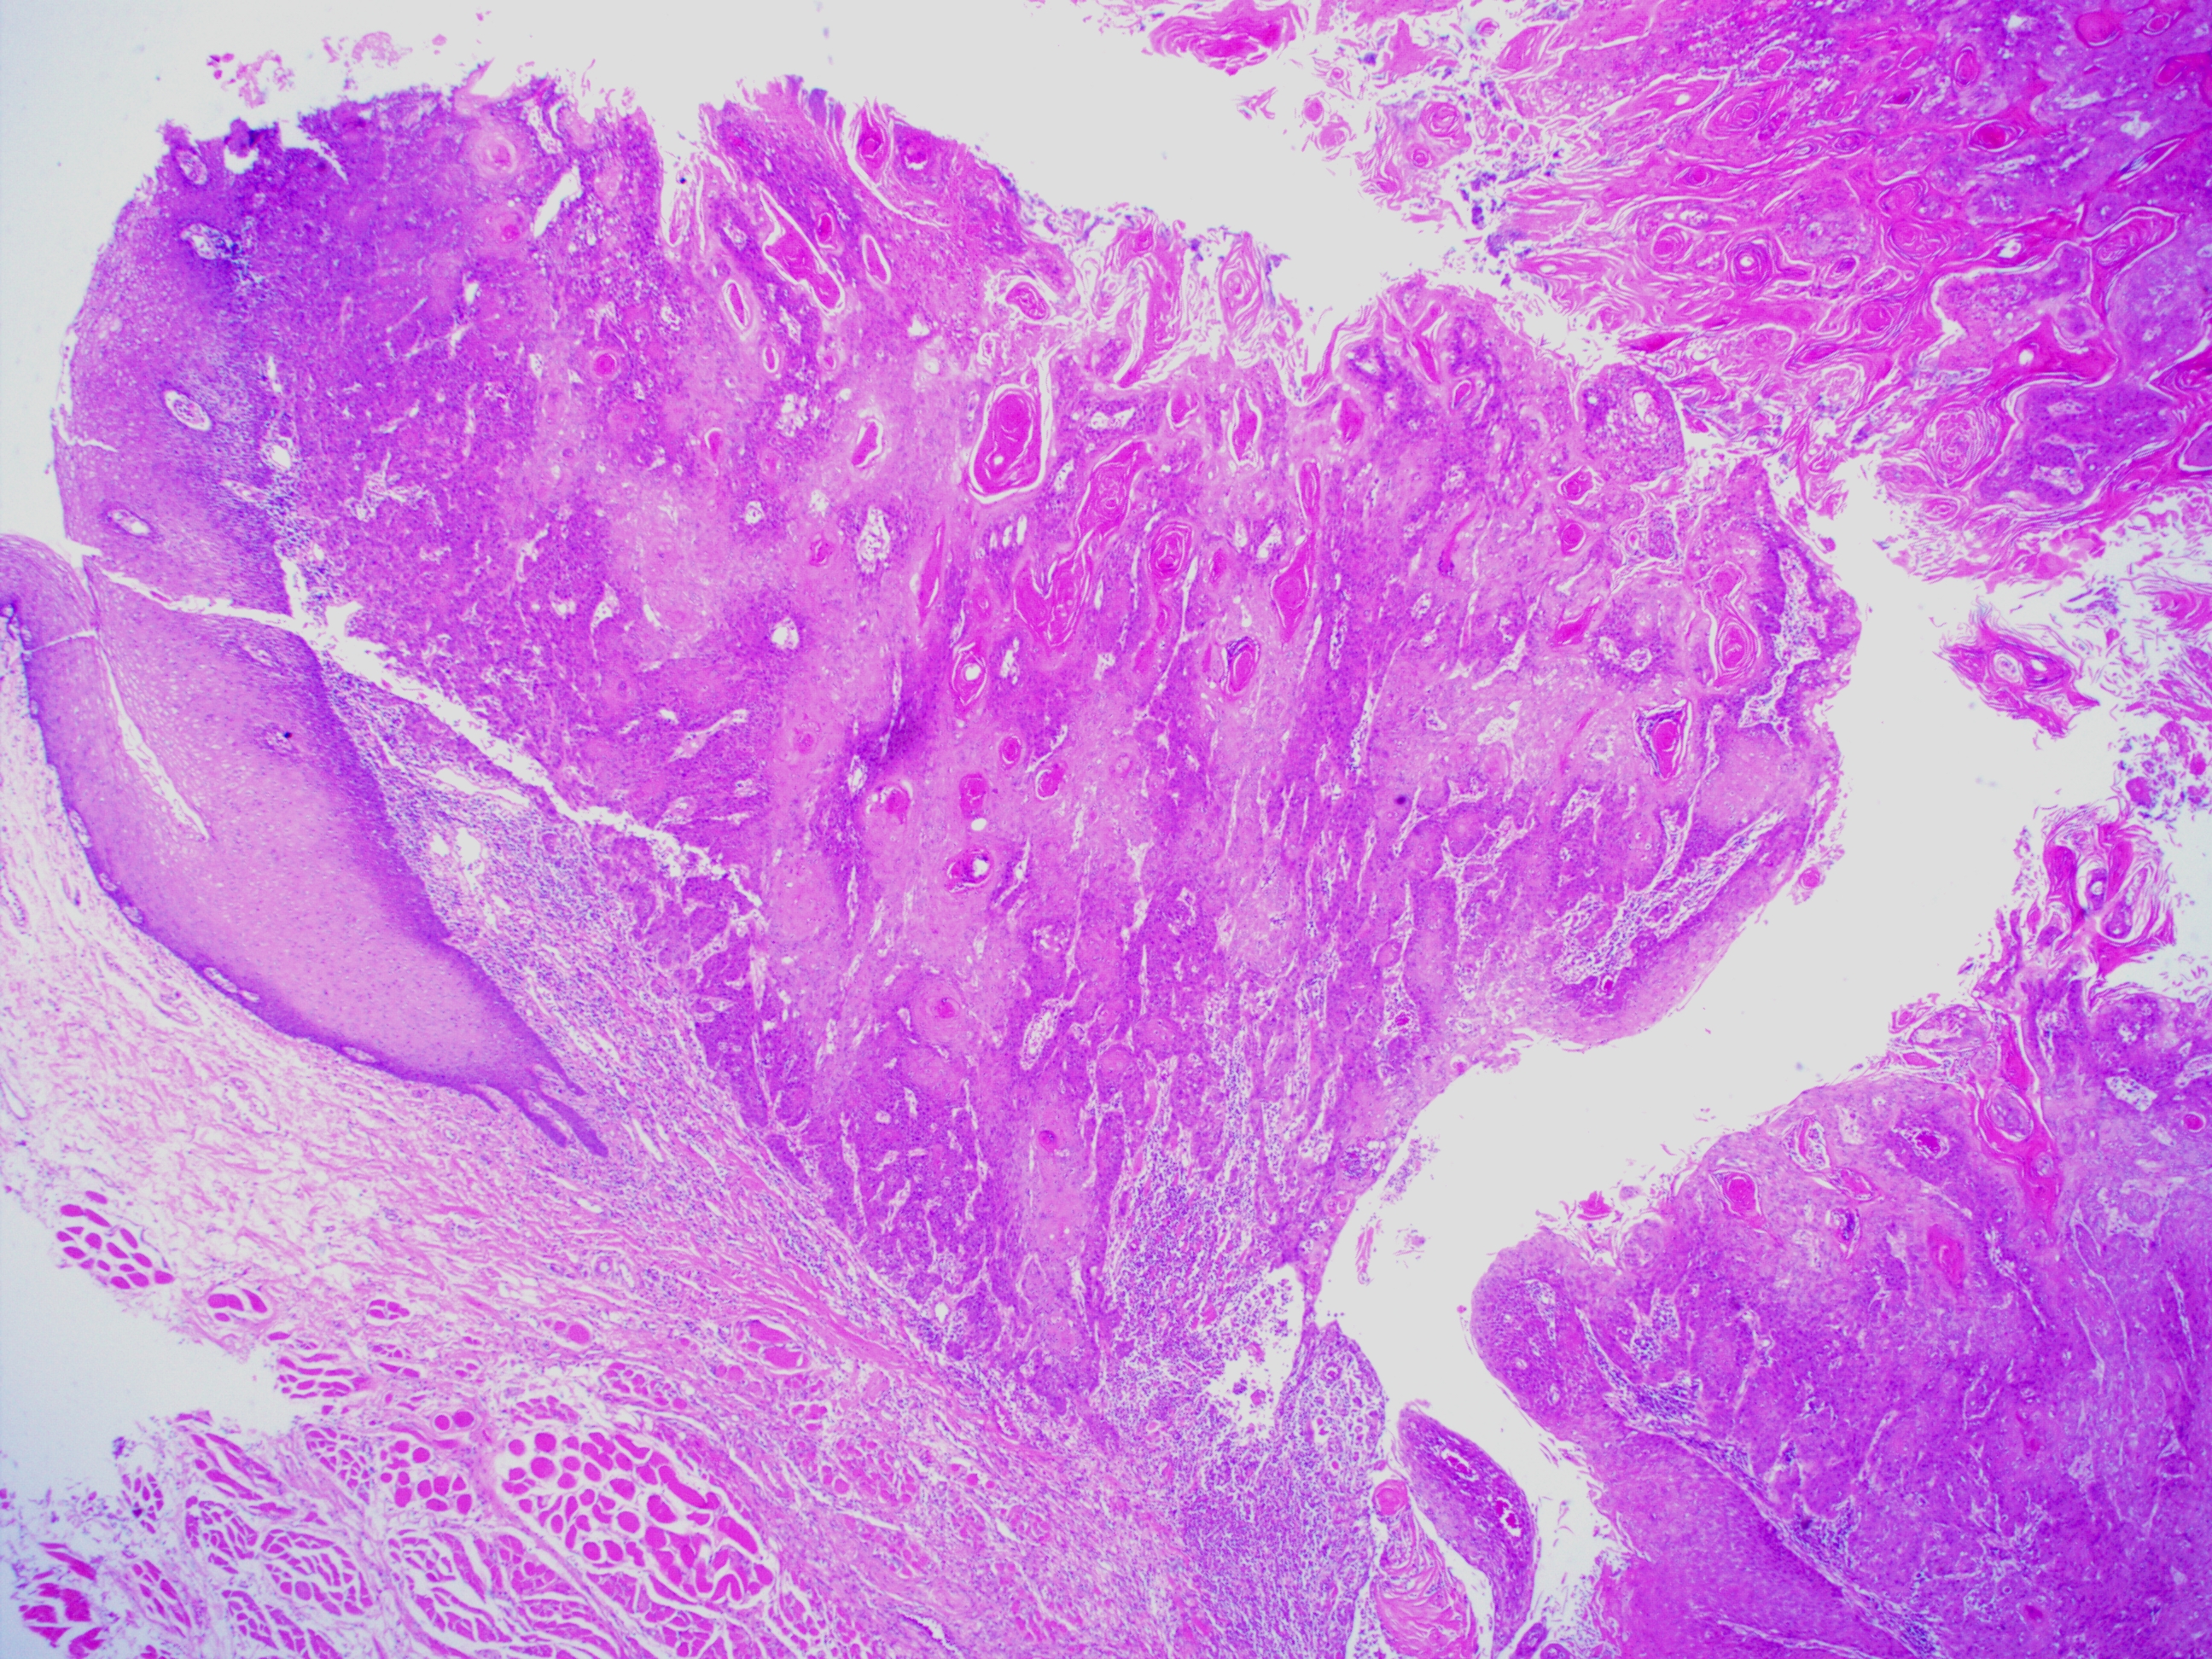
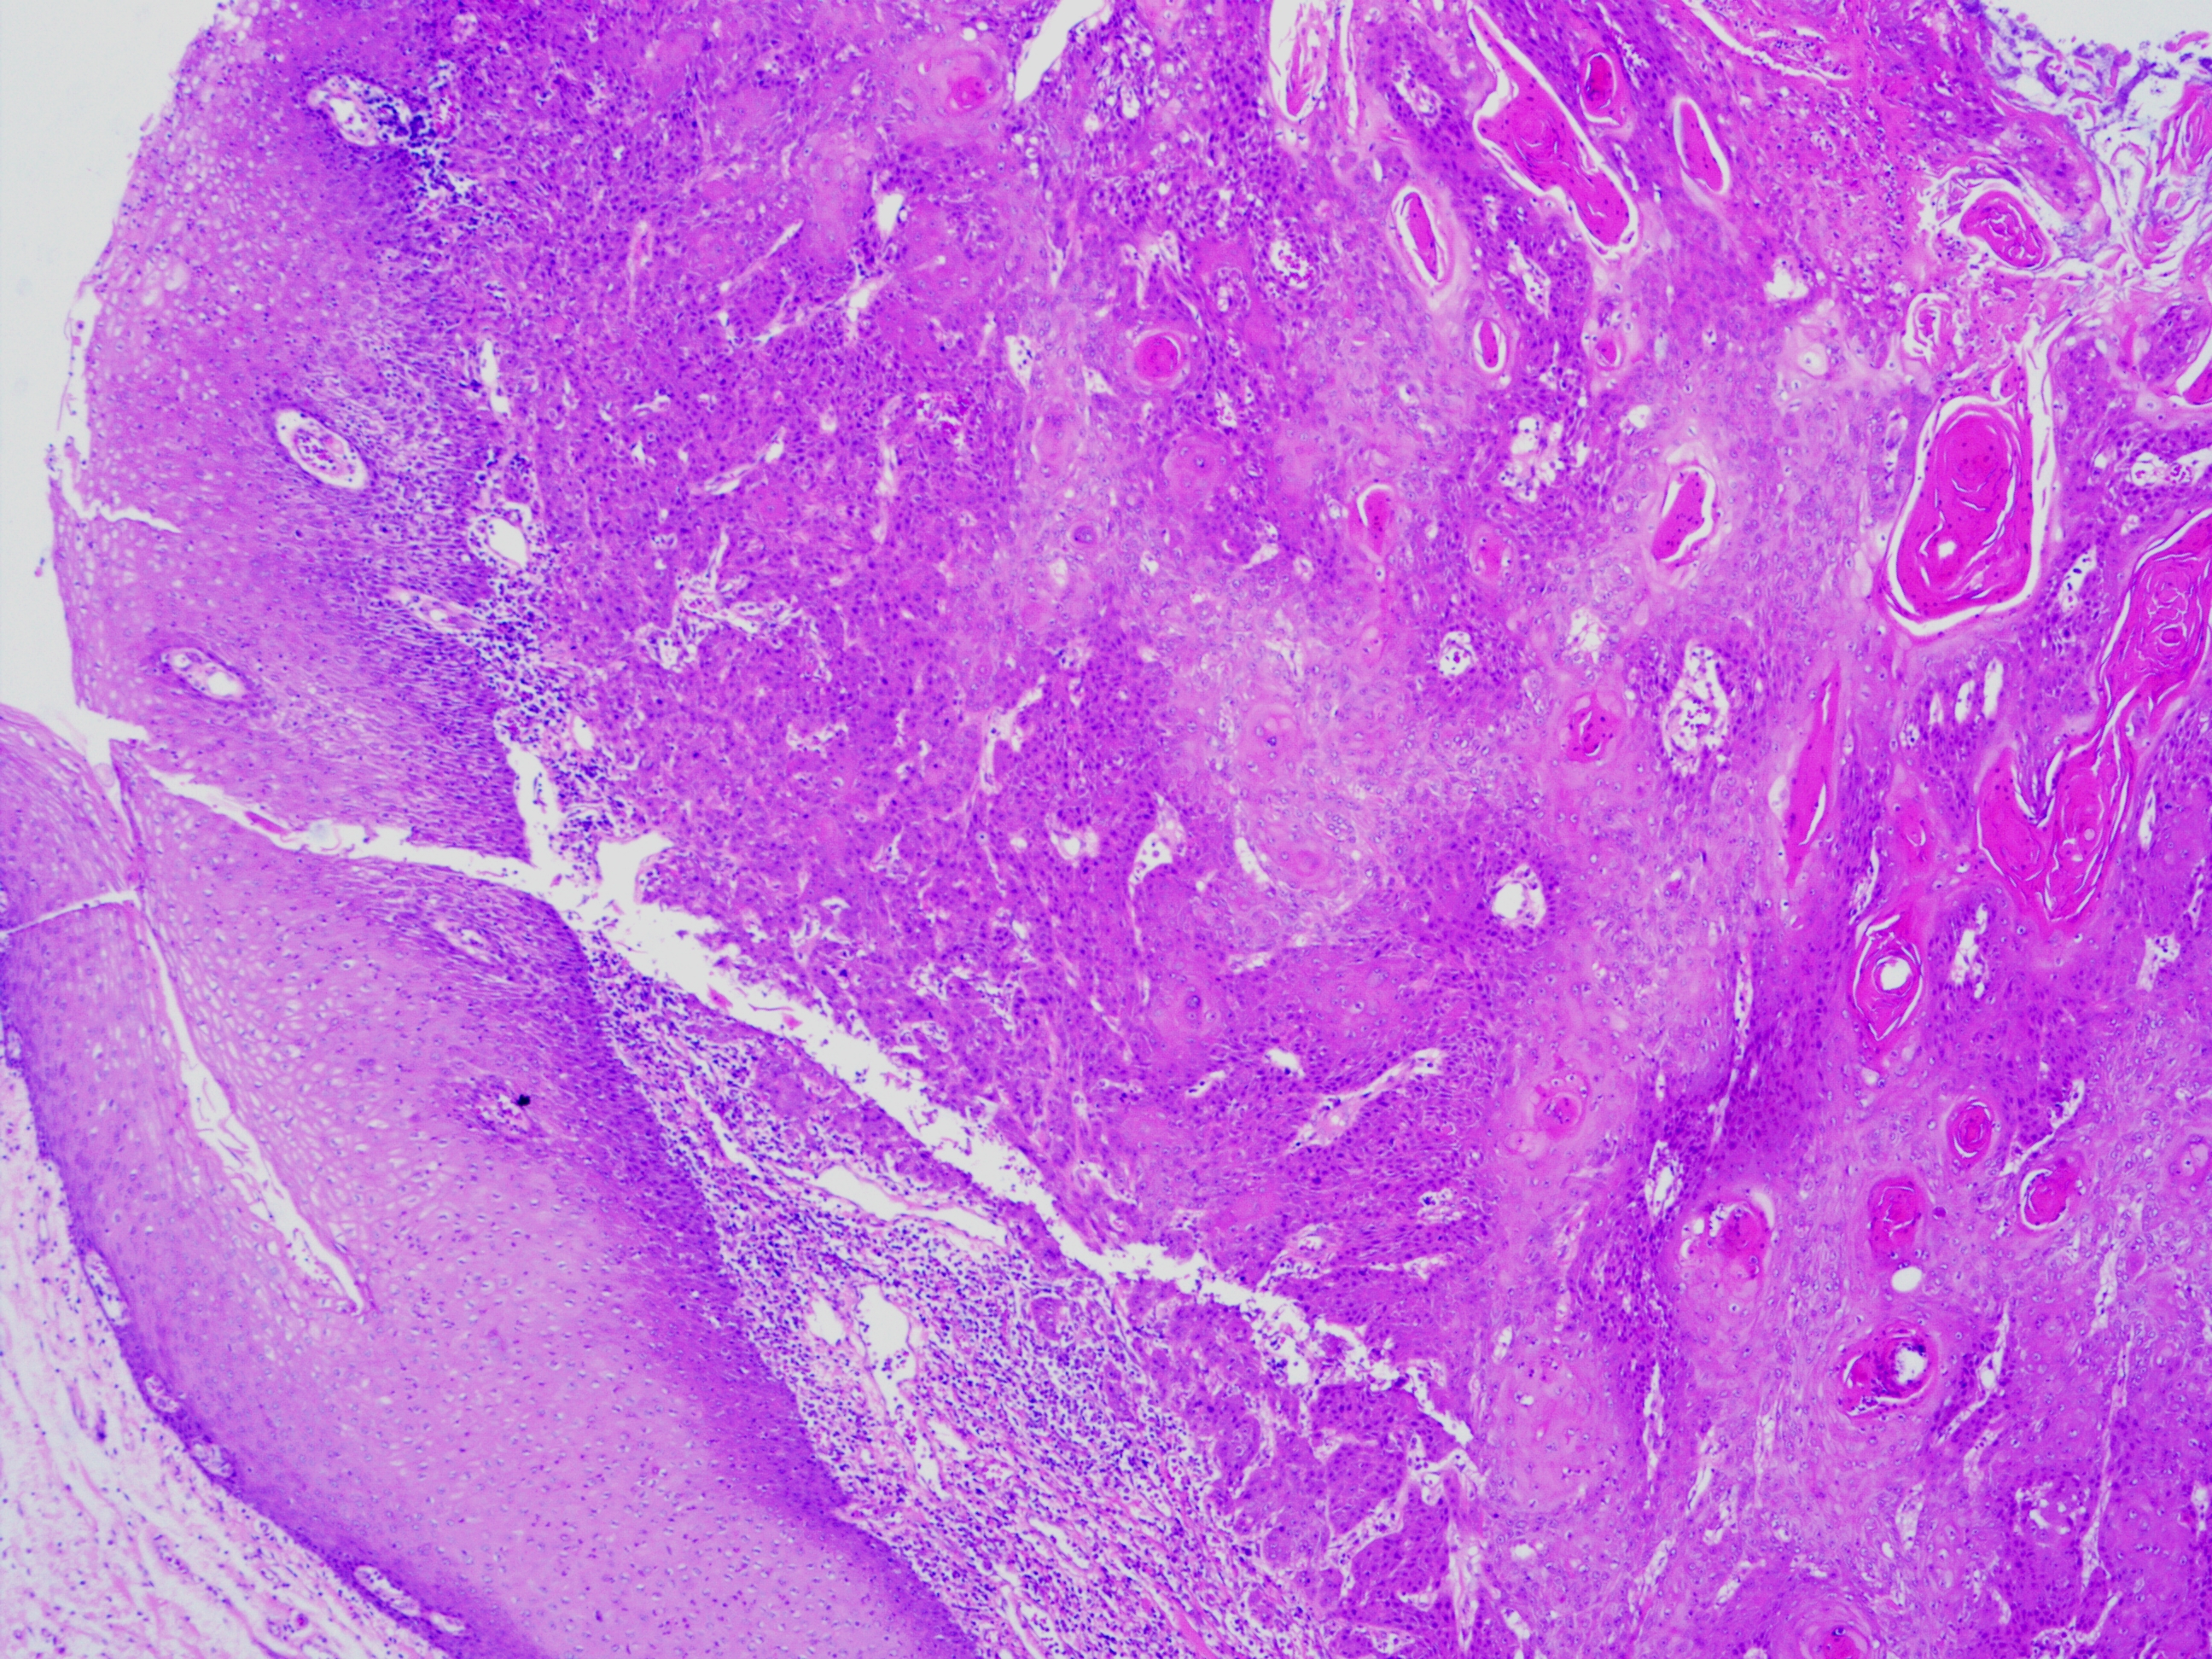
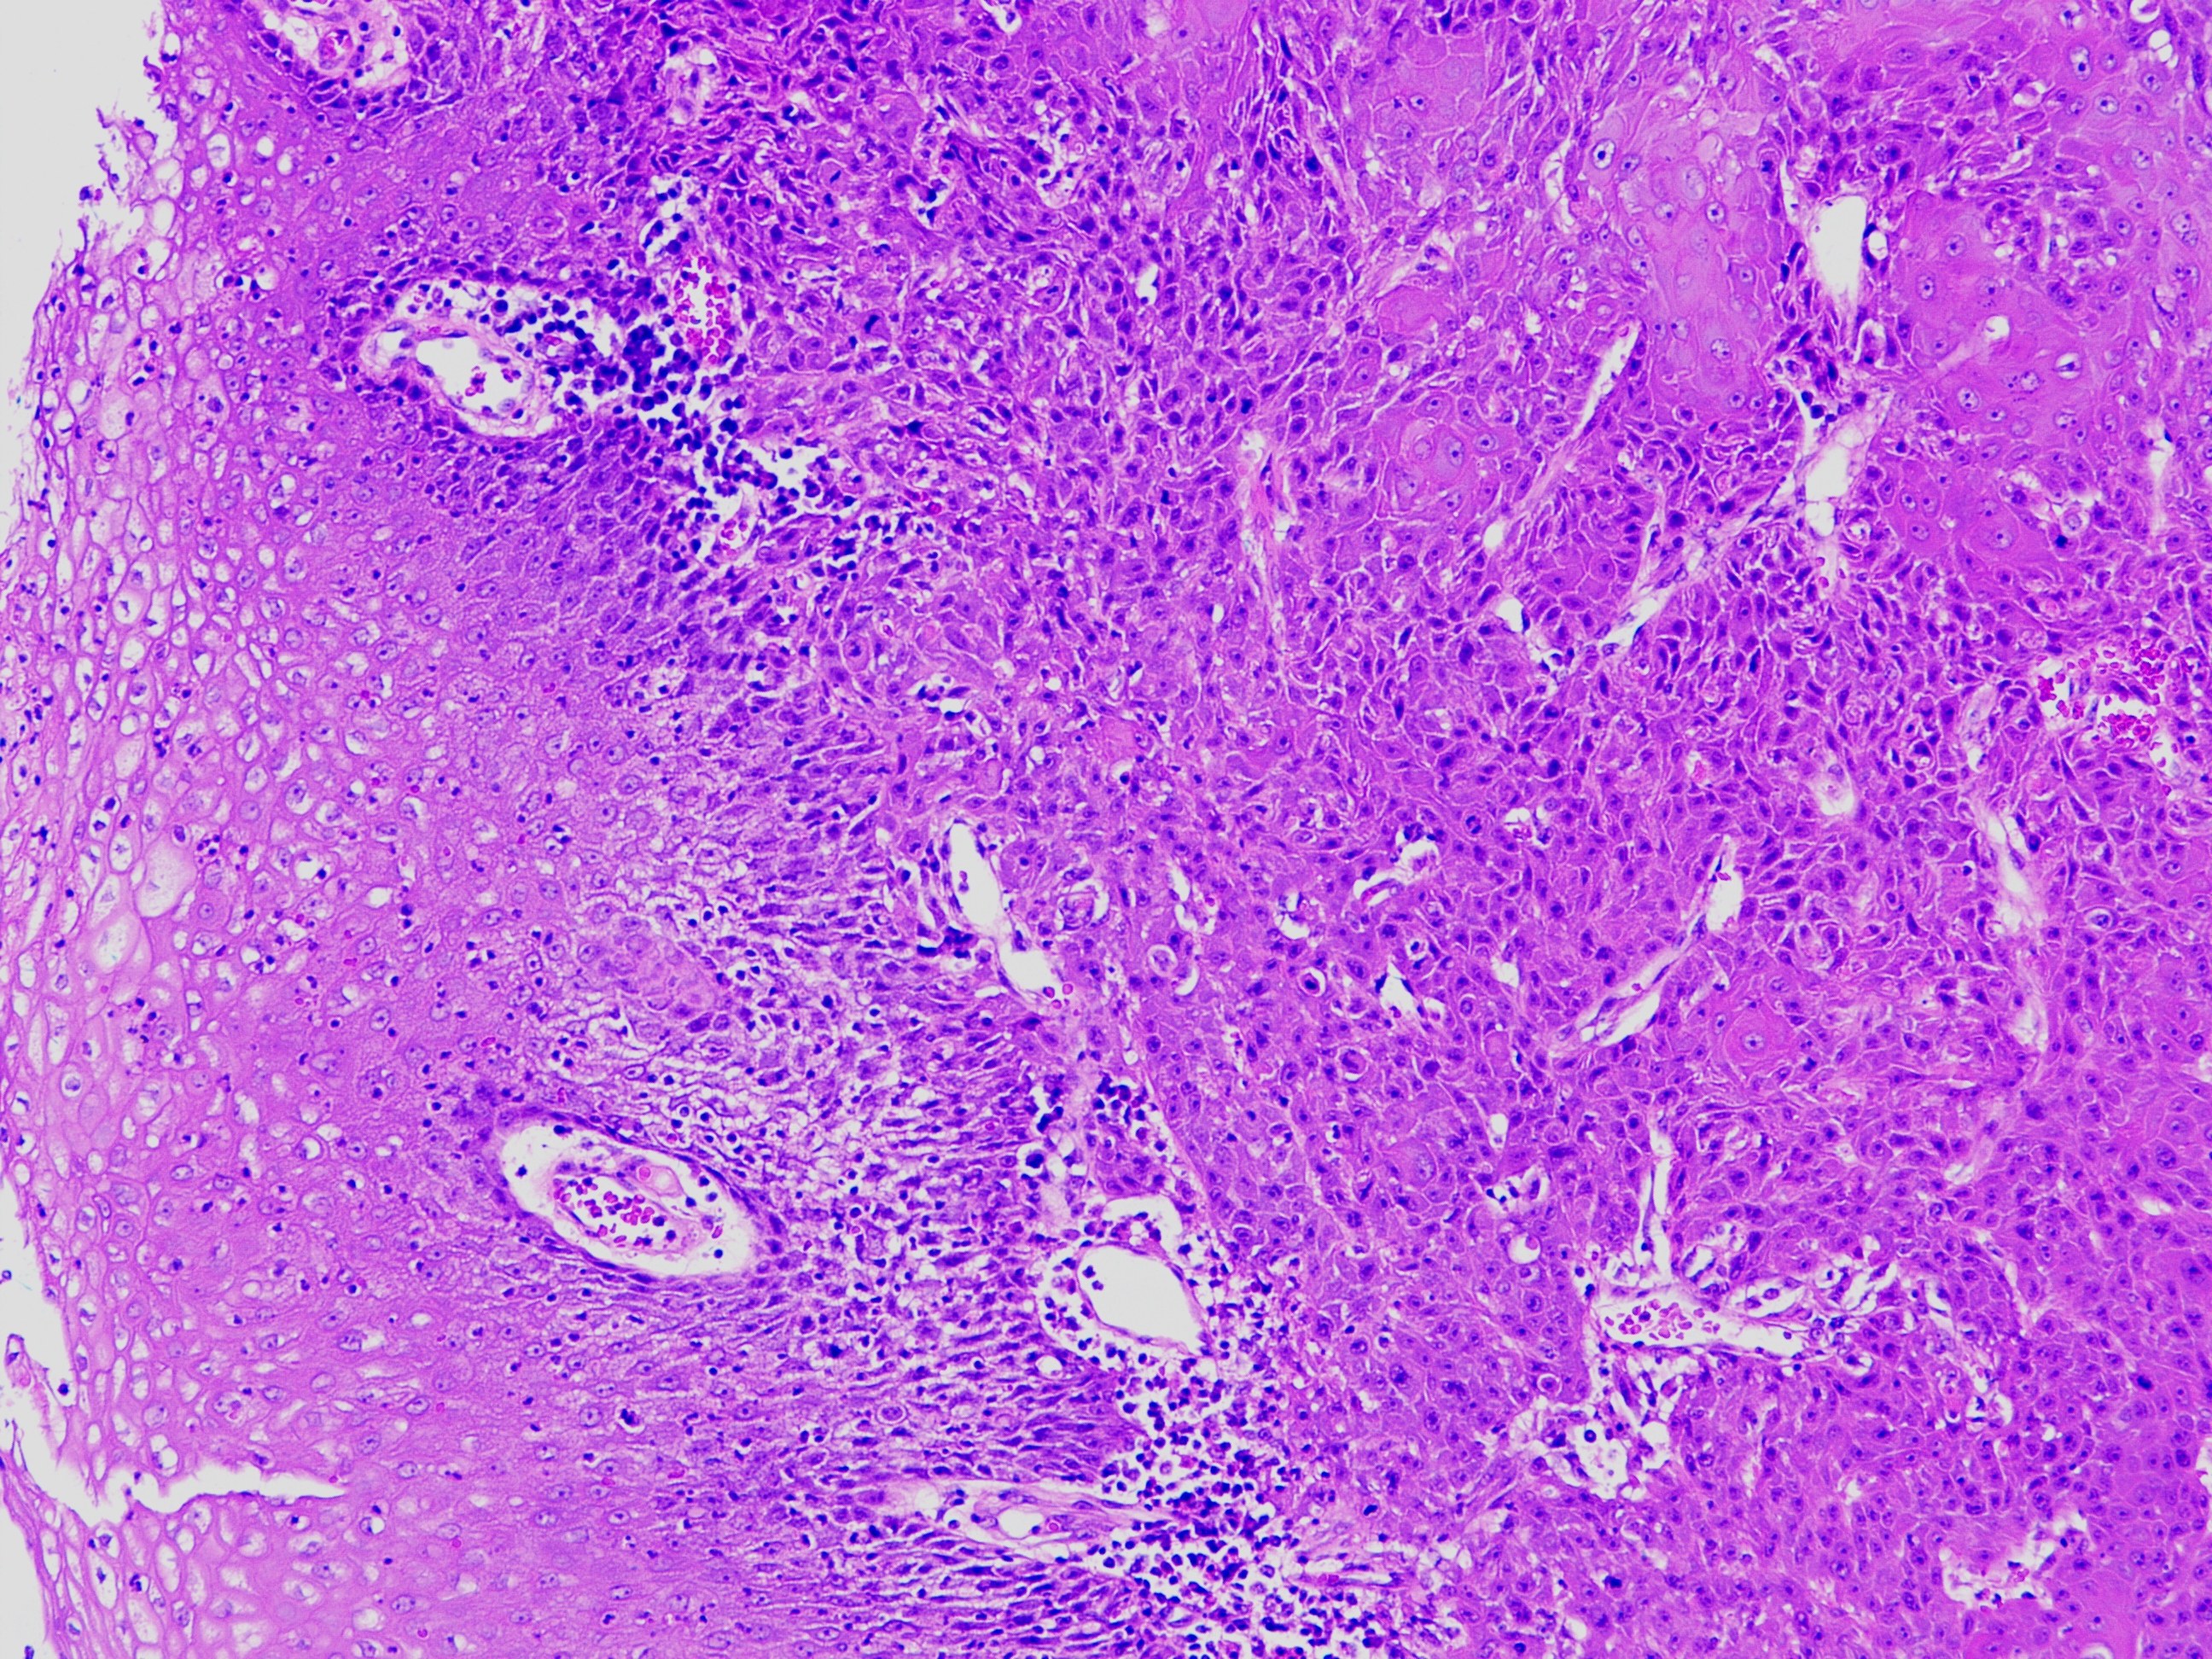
Formalin-fixed, paraffin-embedded tissue from the gingiva or jaw, stained with H&E; three microscope photos from the tumor at total magnifications of 20×, 40× and 100×, in that order.
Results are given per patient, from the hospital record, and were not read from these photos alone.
The patient's tumor was reported as moderately differentiated oral squamous cell carcinoma. No evidence of vascular invasion, perineural invasion or lymph node metastasis is recorded. The resection margin was recorded as clear of tumor.